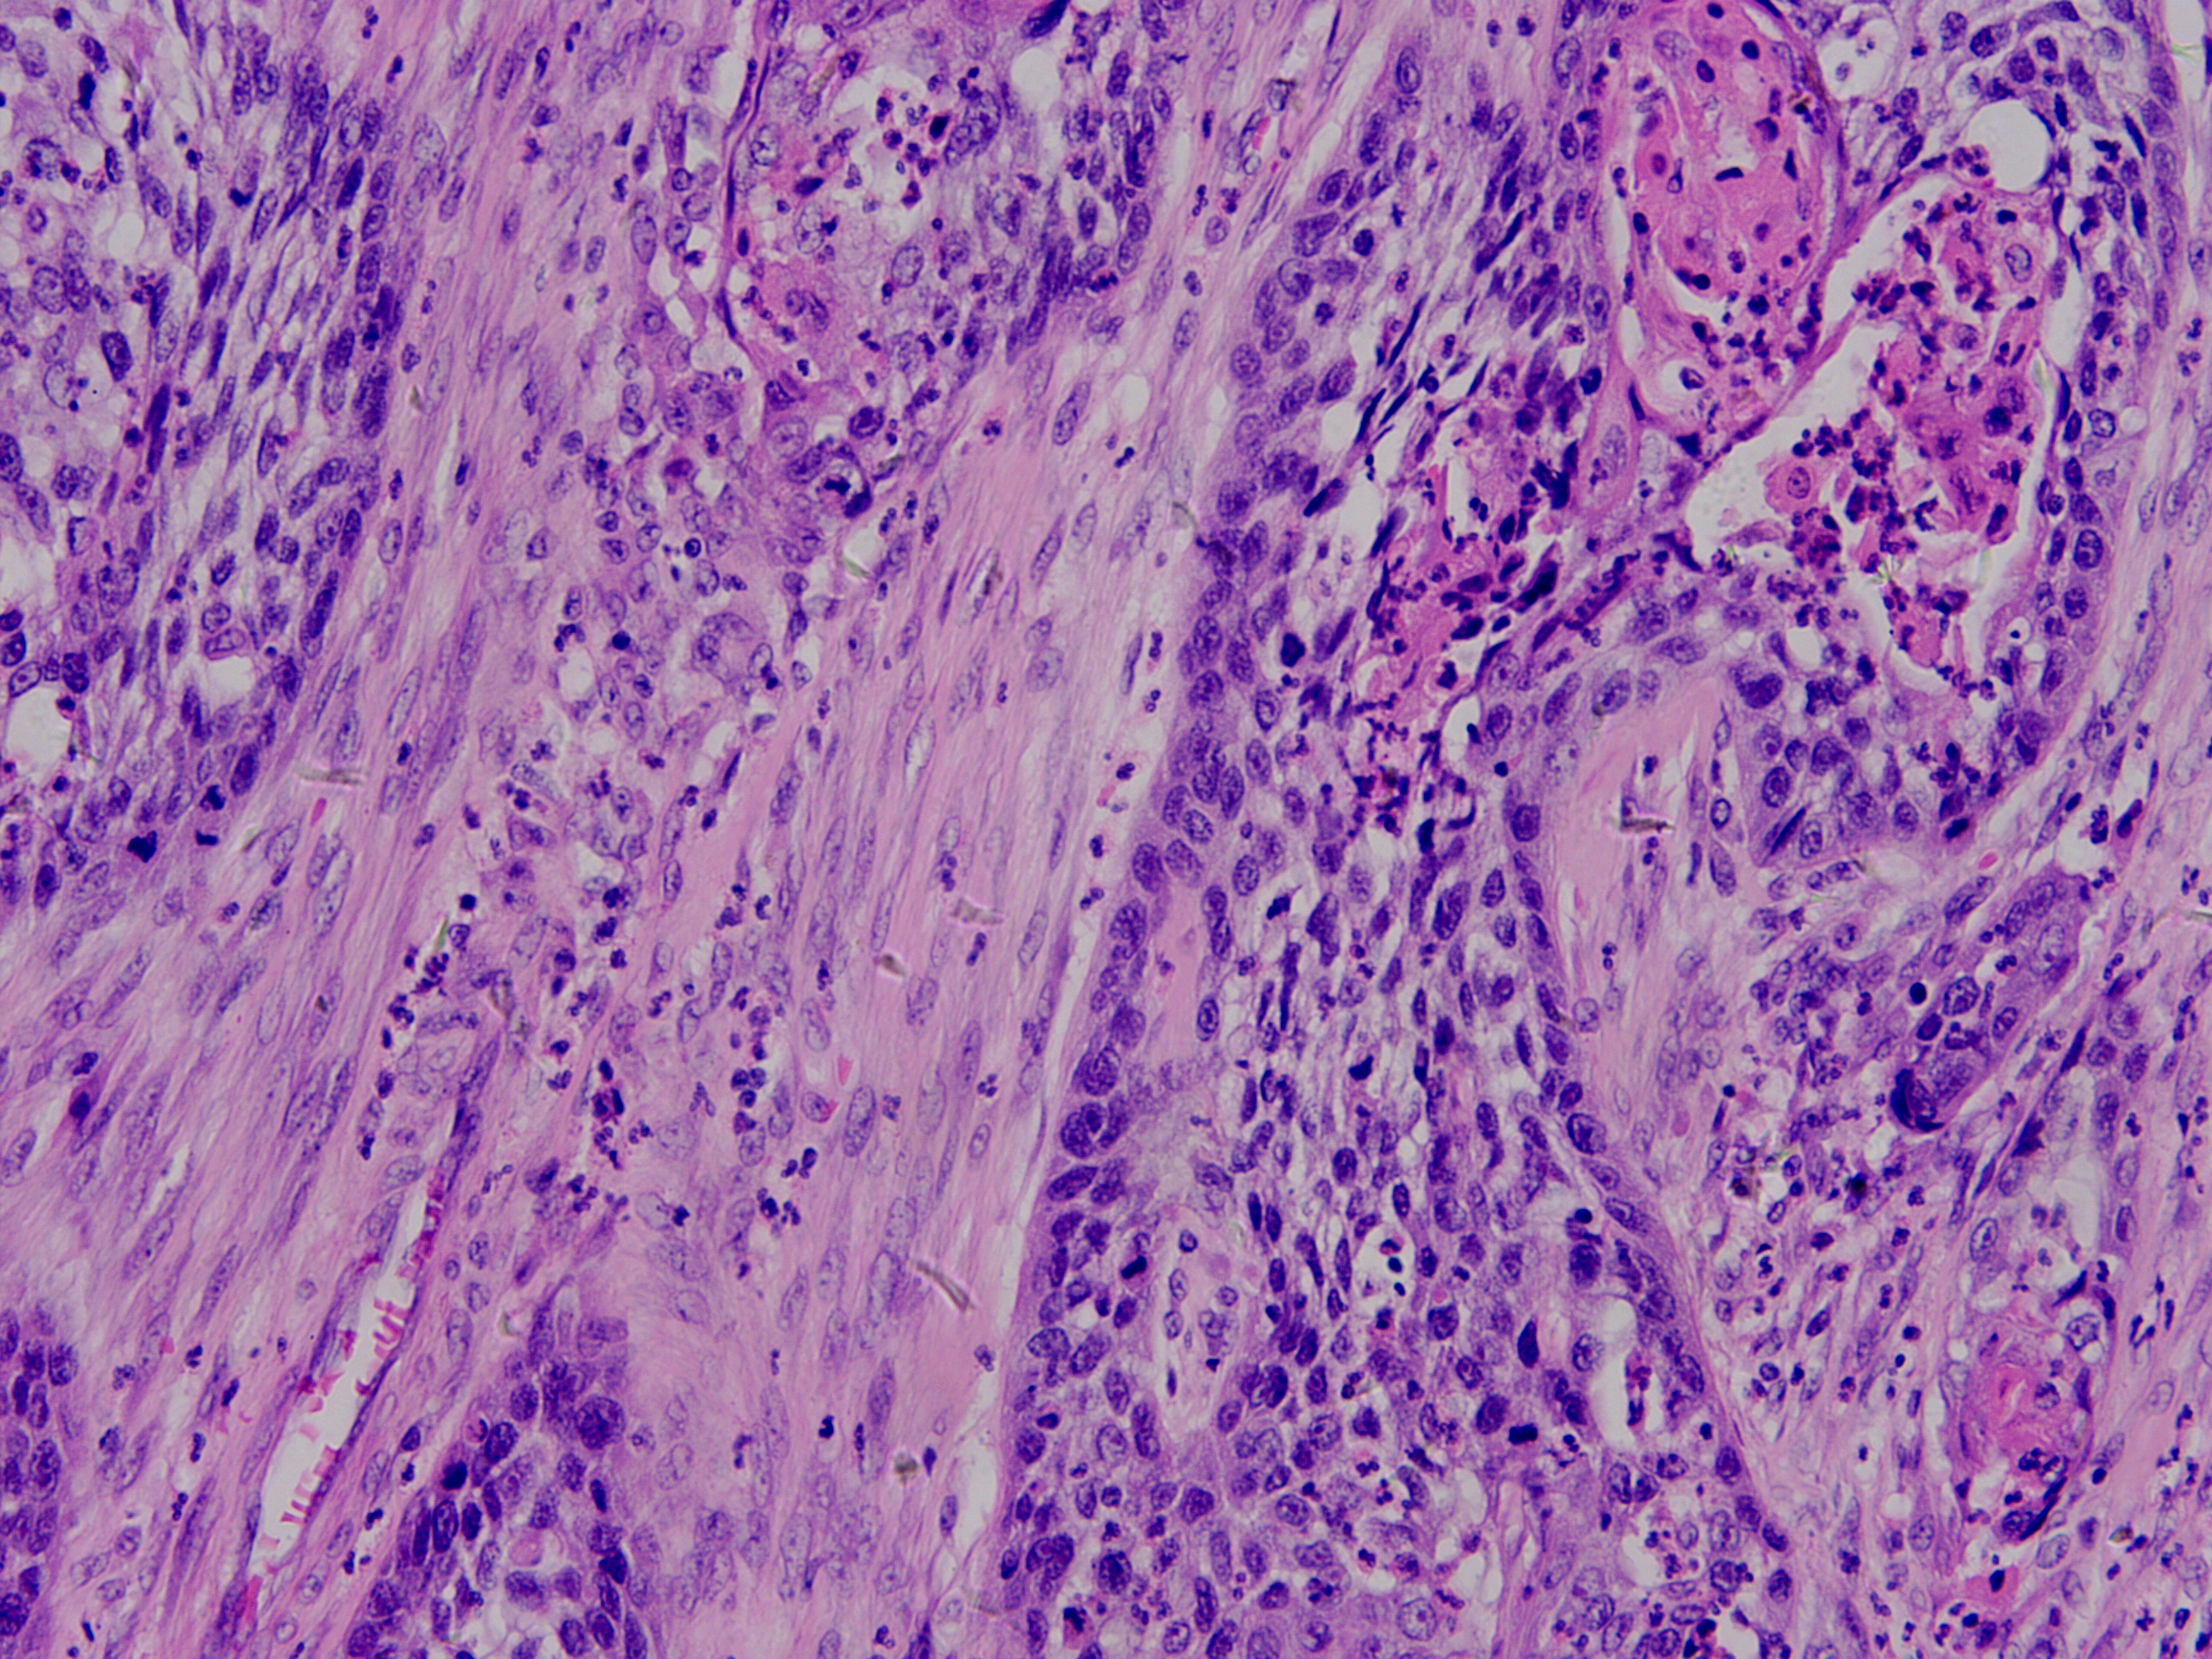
Image 1: H&E stain, original magnification ×200.
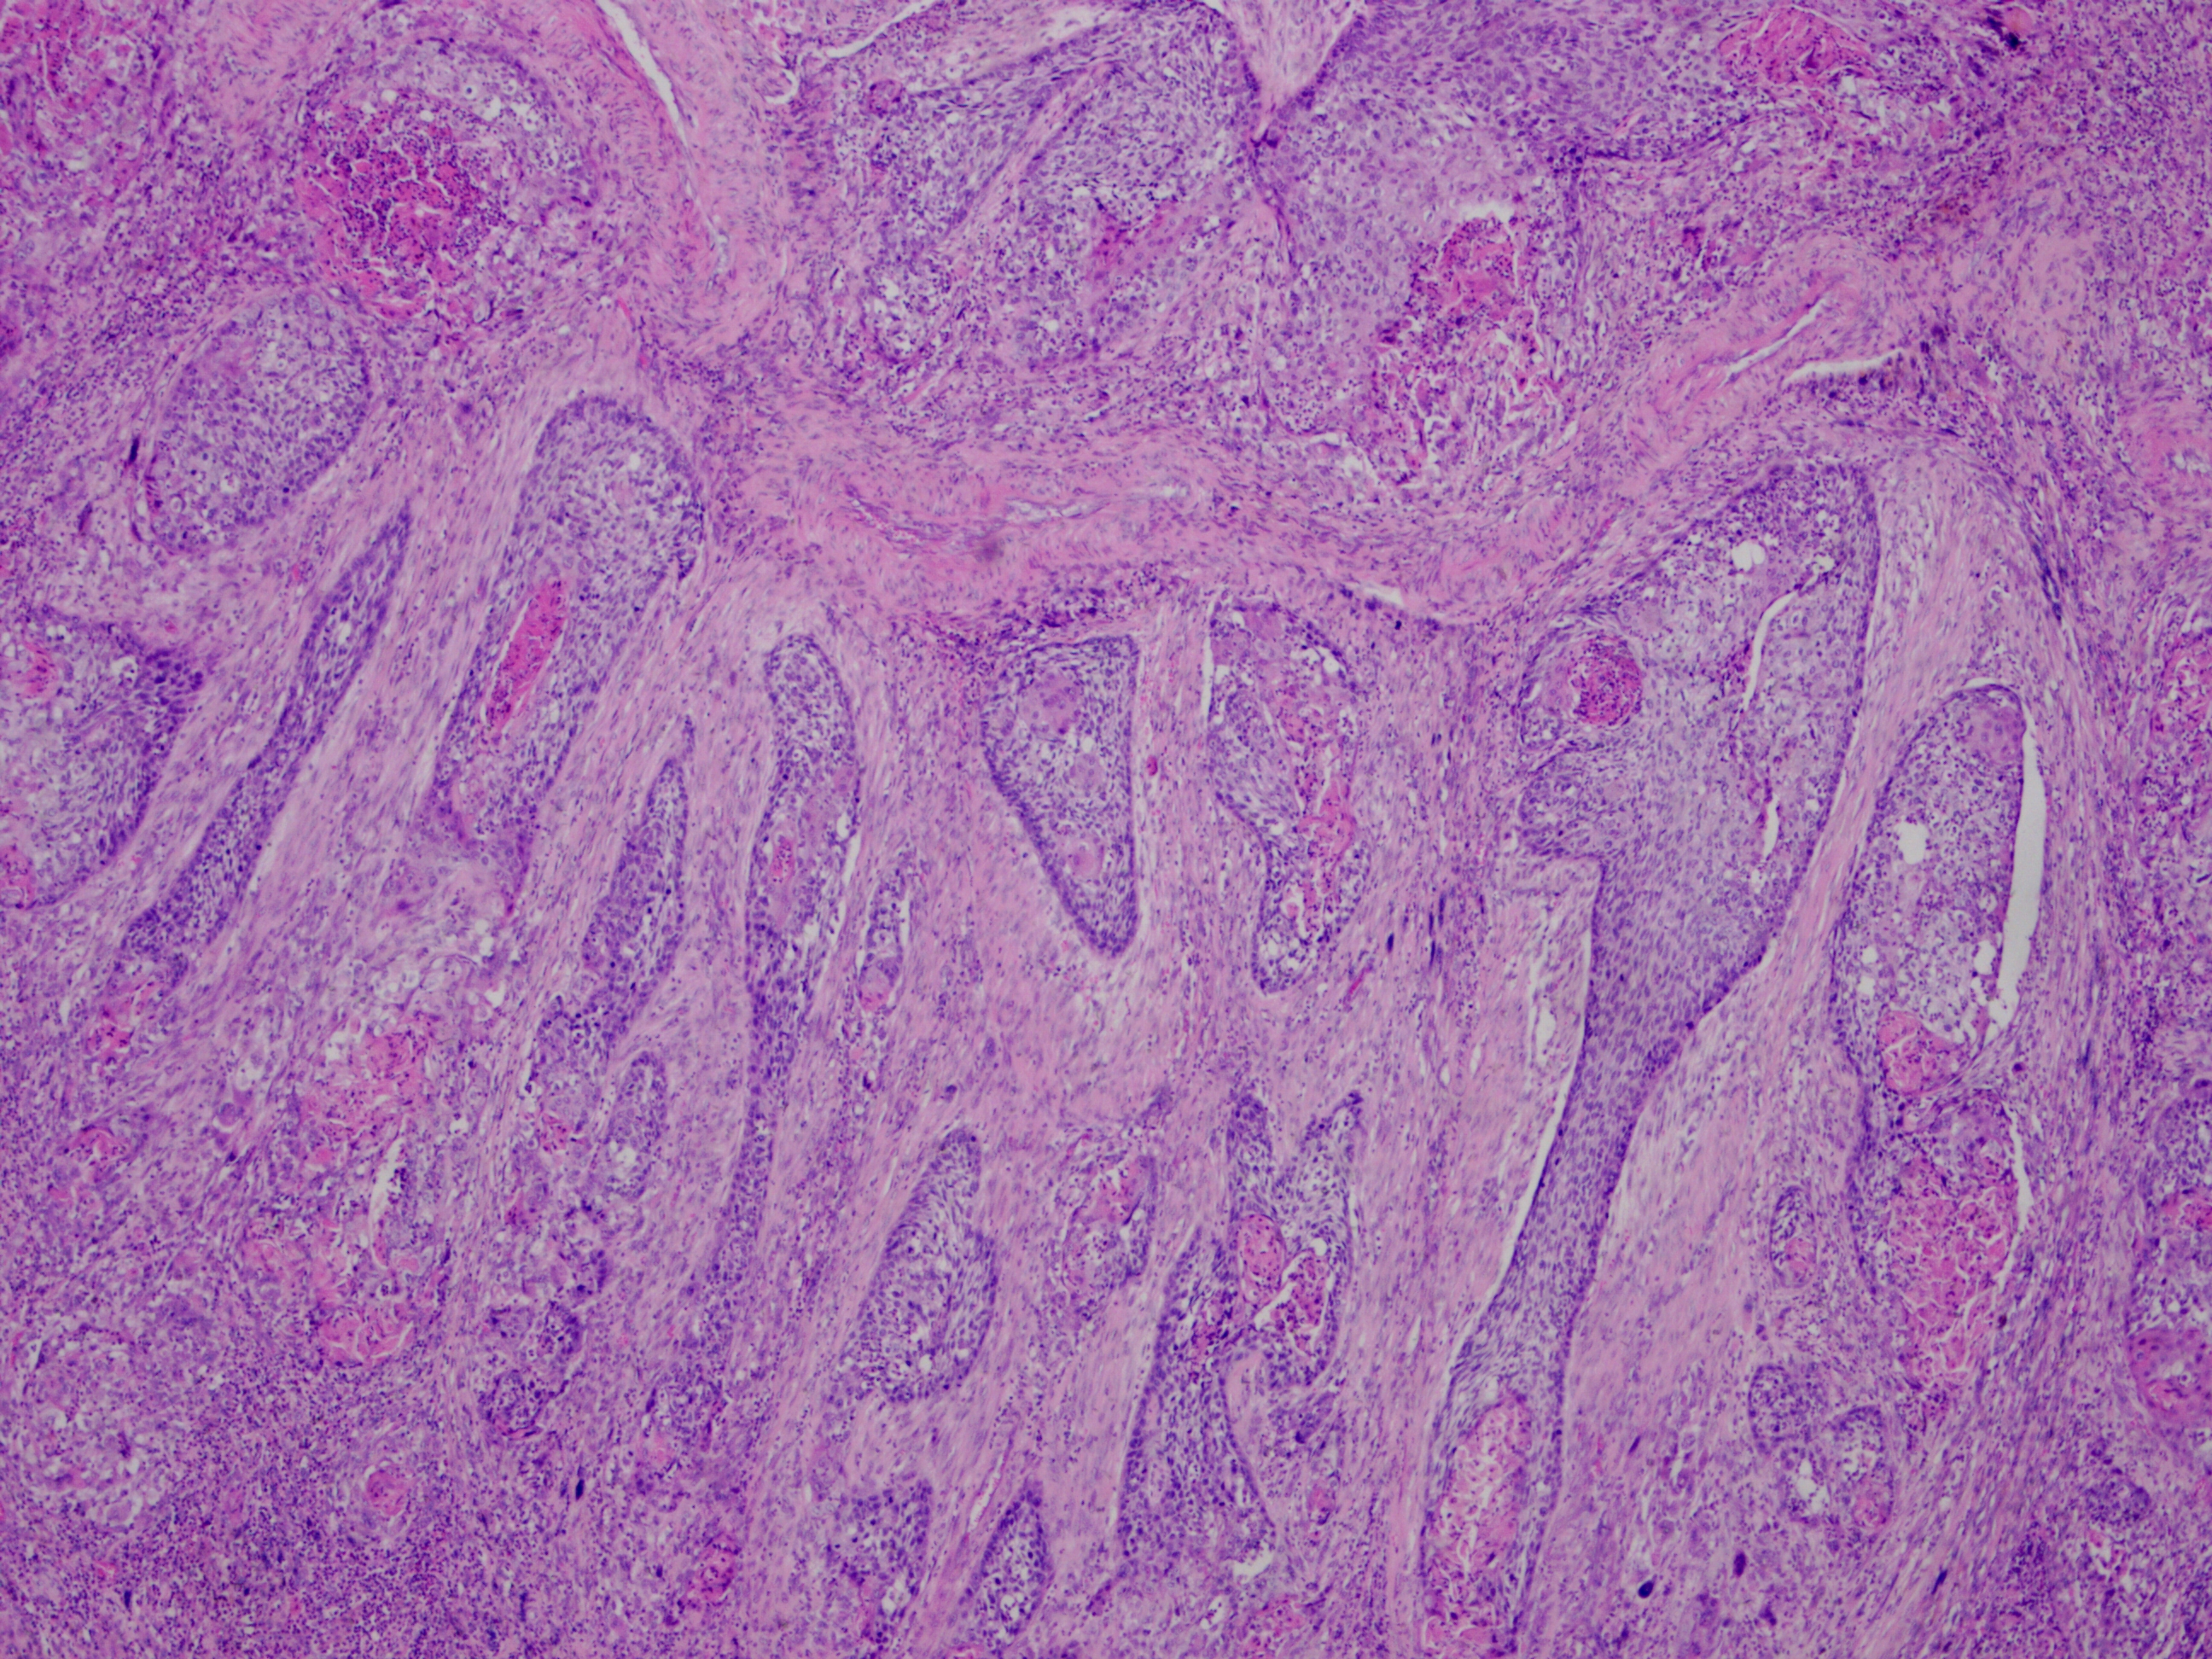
Image 2: H&E stain, original magnification ×40.
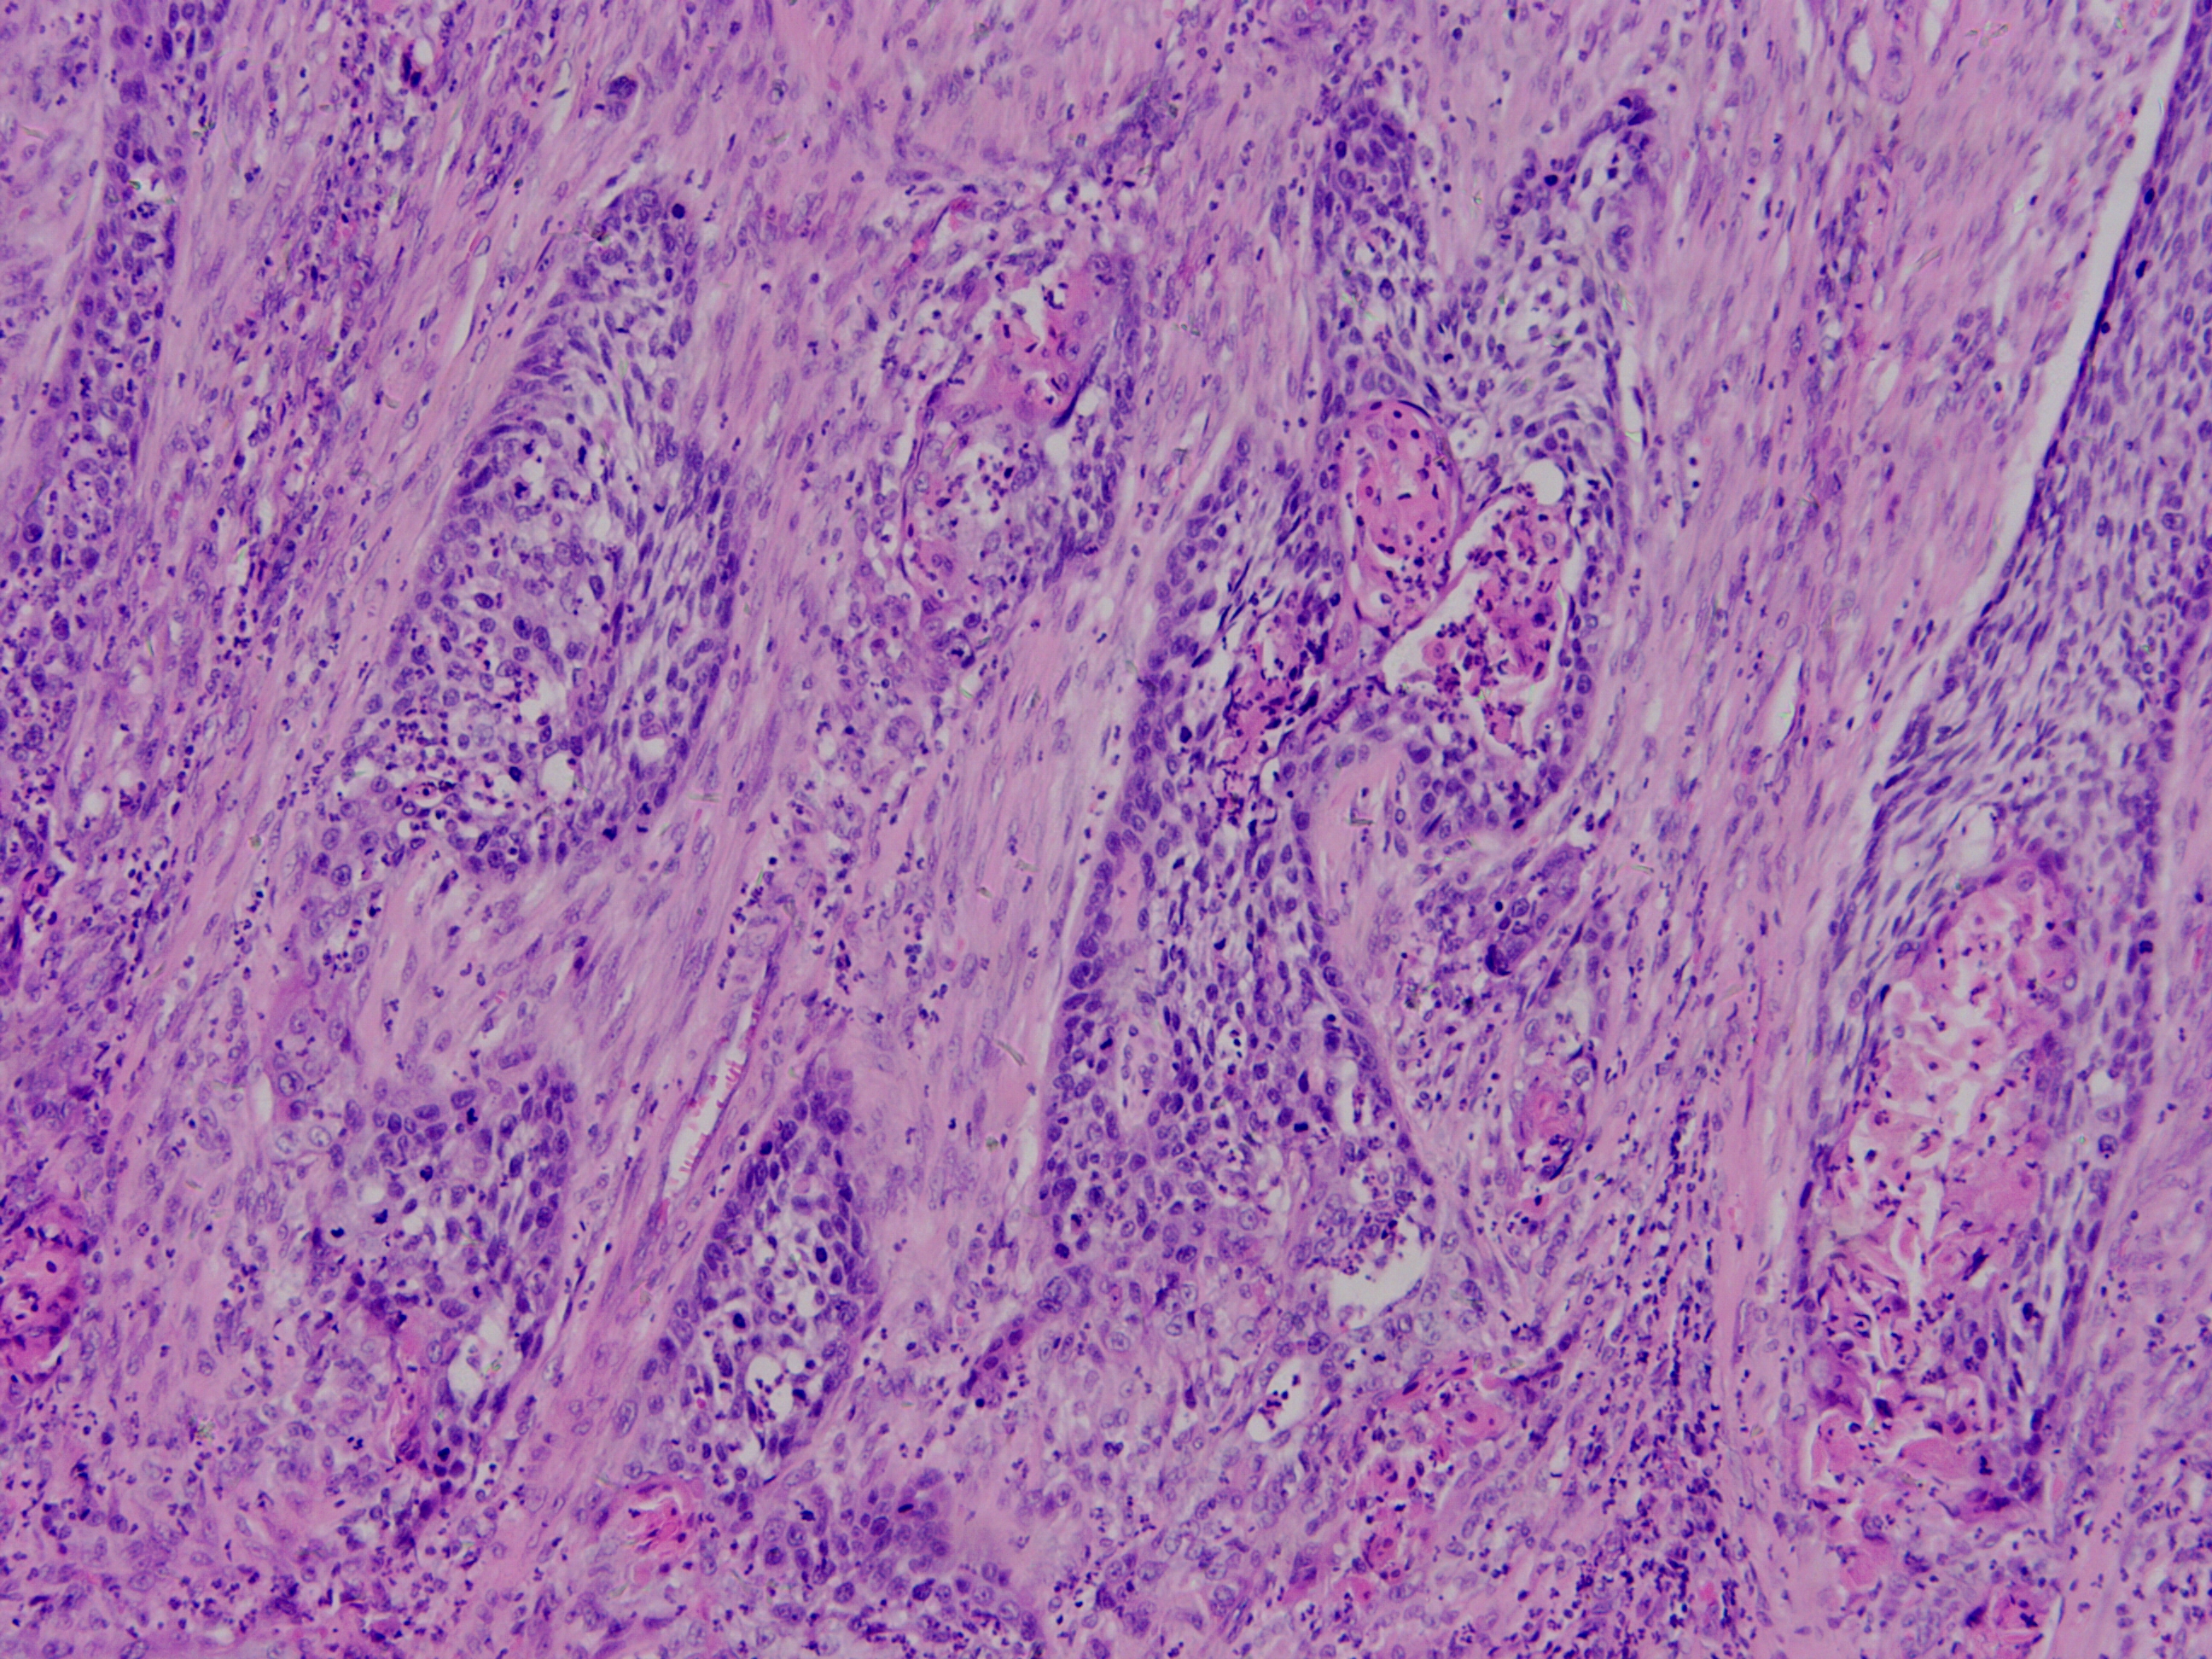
Image 3: H&E stain, original magnification ×100.
Histology of a lesion of the oropharynx or palate (H&E). The pathologist photographed the core of the tumor.
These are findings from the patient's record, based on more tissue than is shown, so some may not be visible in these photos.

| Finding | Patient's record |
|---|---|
| Diagnosis | squamous cell carcinoma |
| Differentiation | moderately differentiated |
| Vascular invasion | yes |
| Perineural invasion | none recorded |
| Metastasis to head and neck lymph nodes | yes |
| Resection margin | clear of tumor |